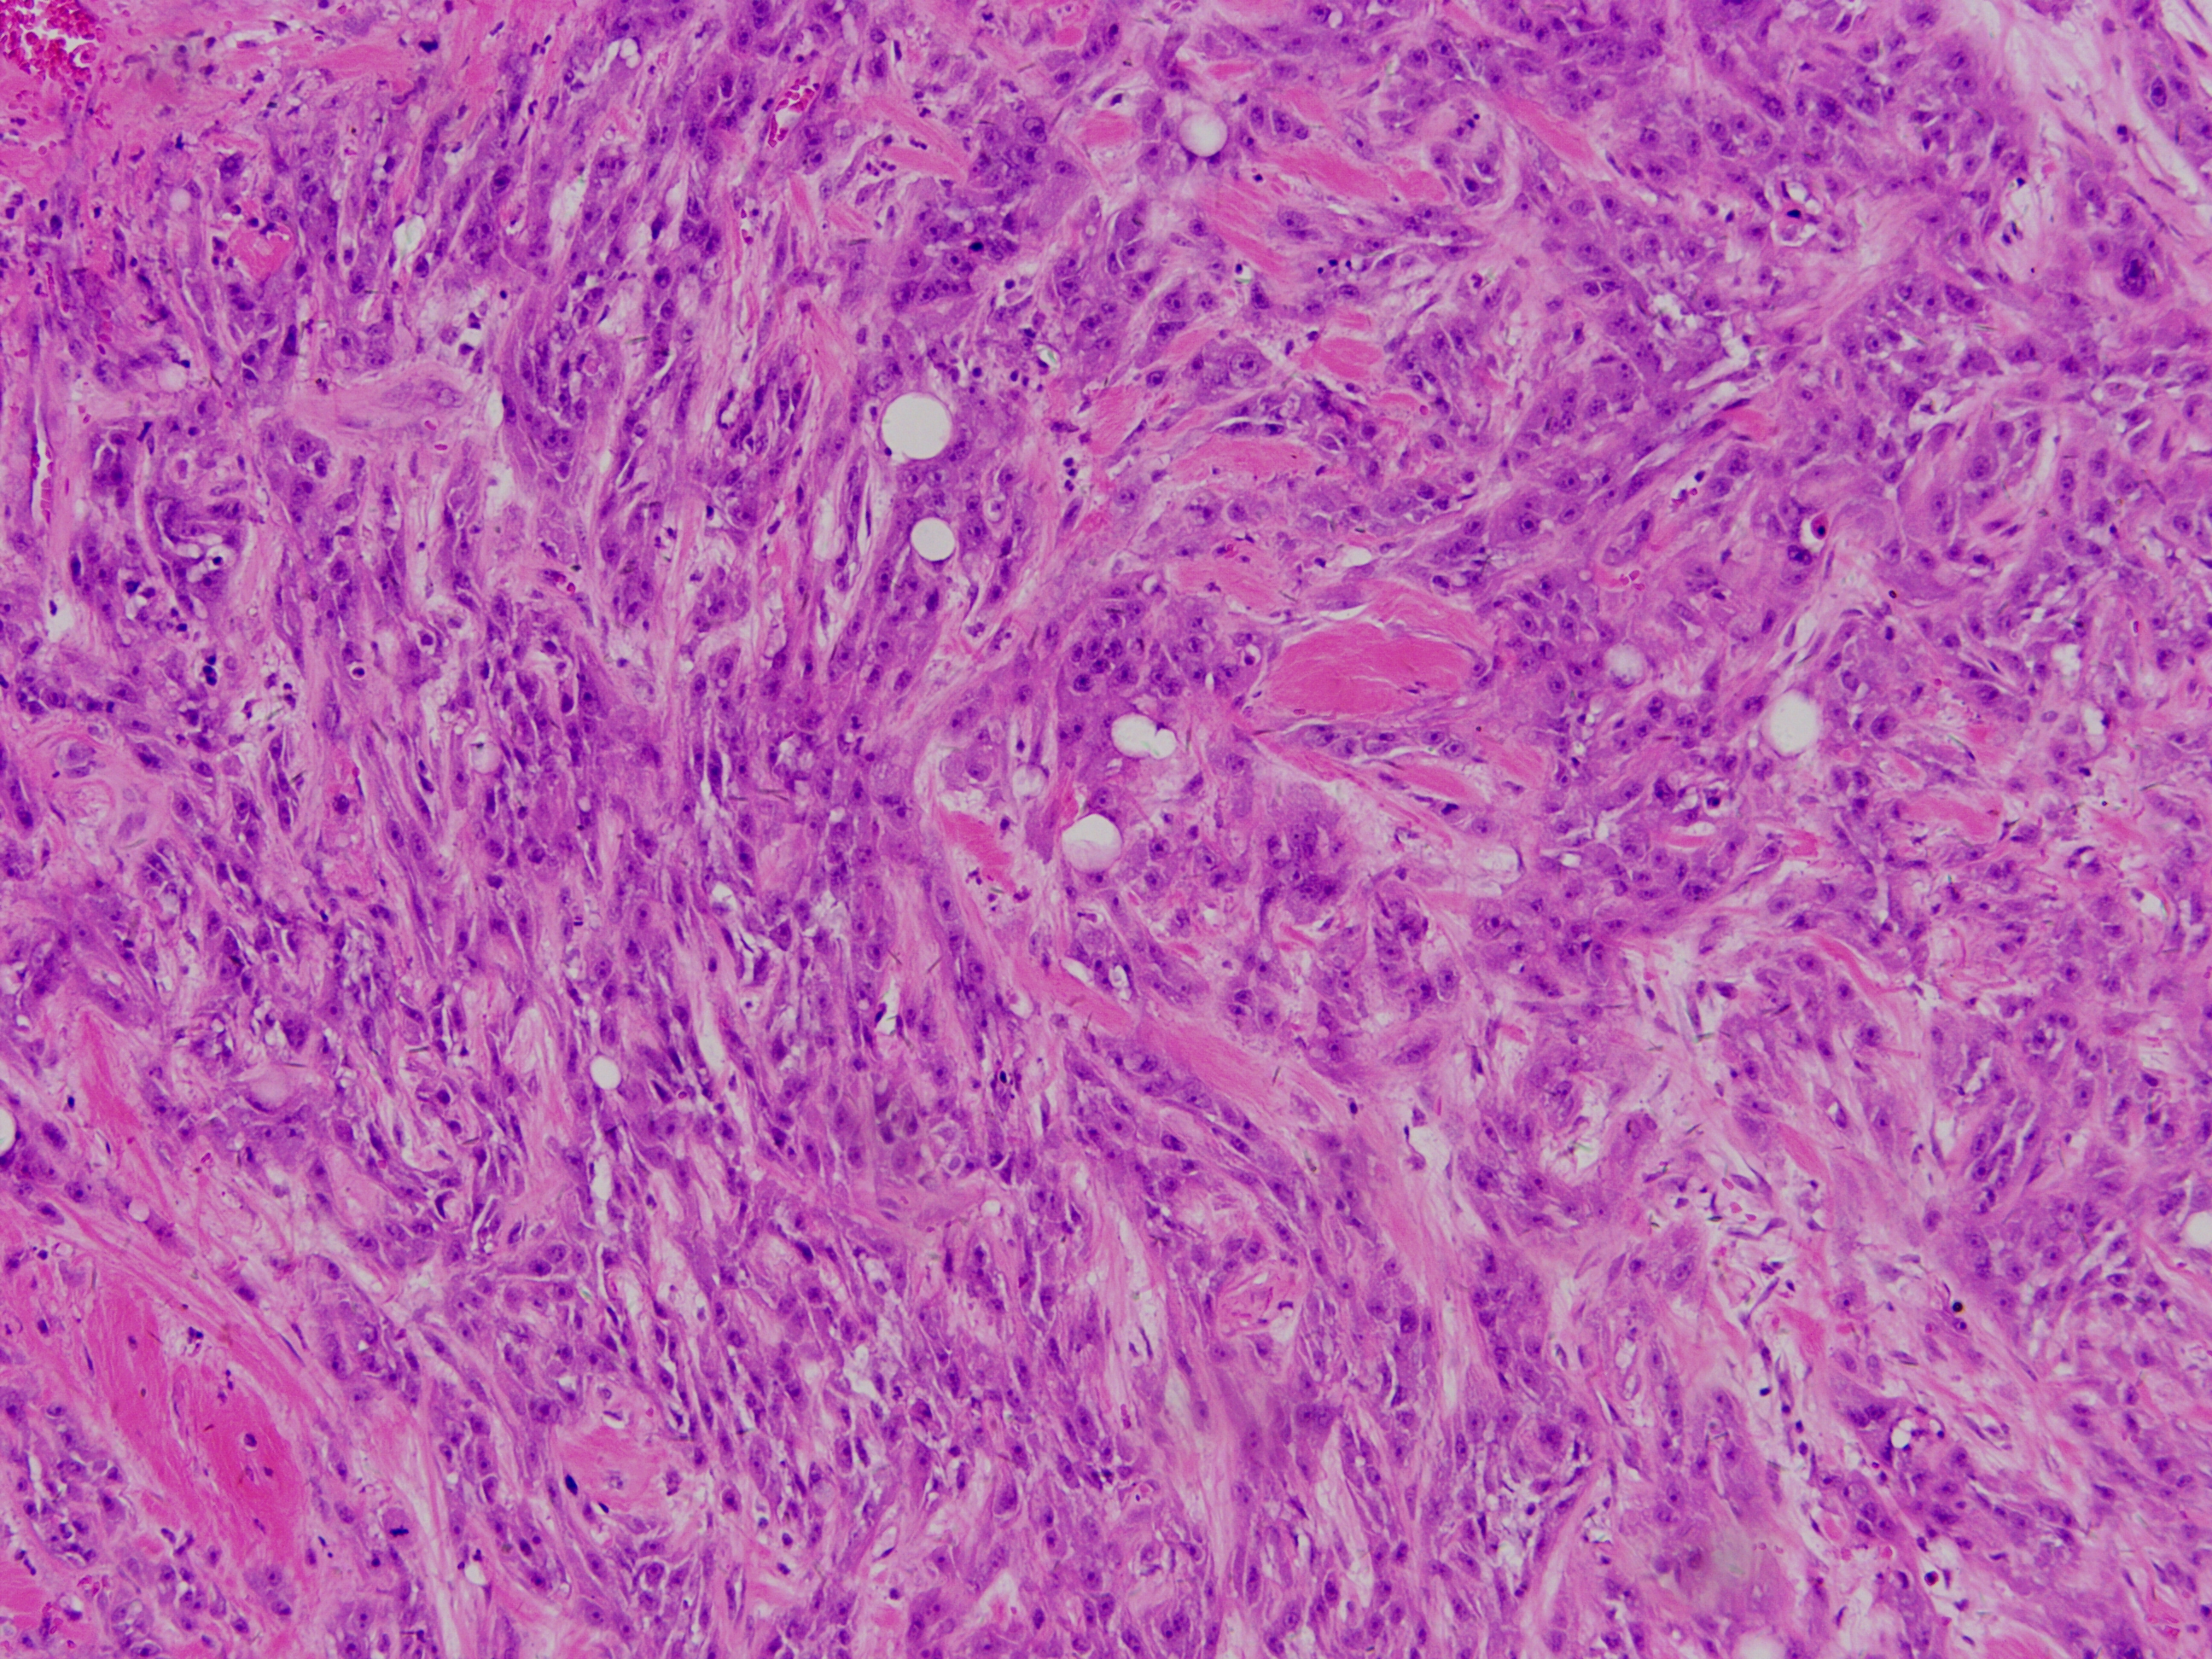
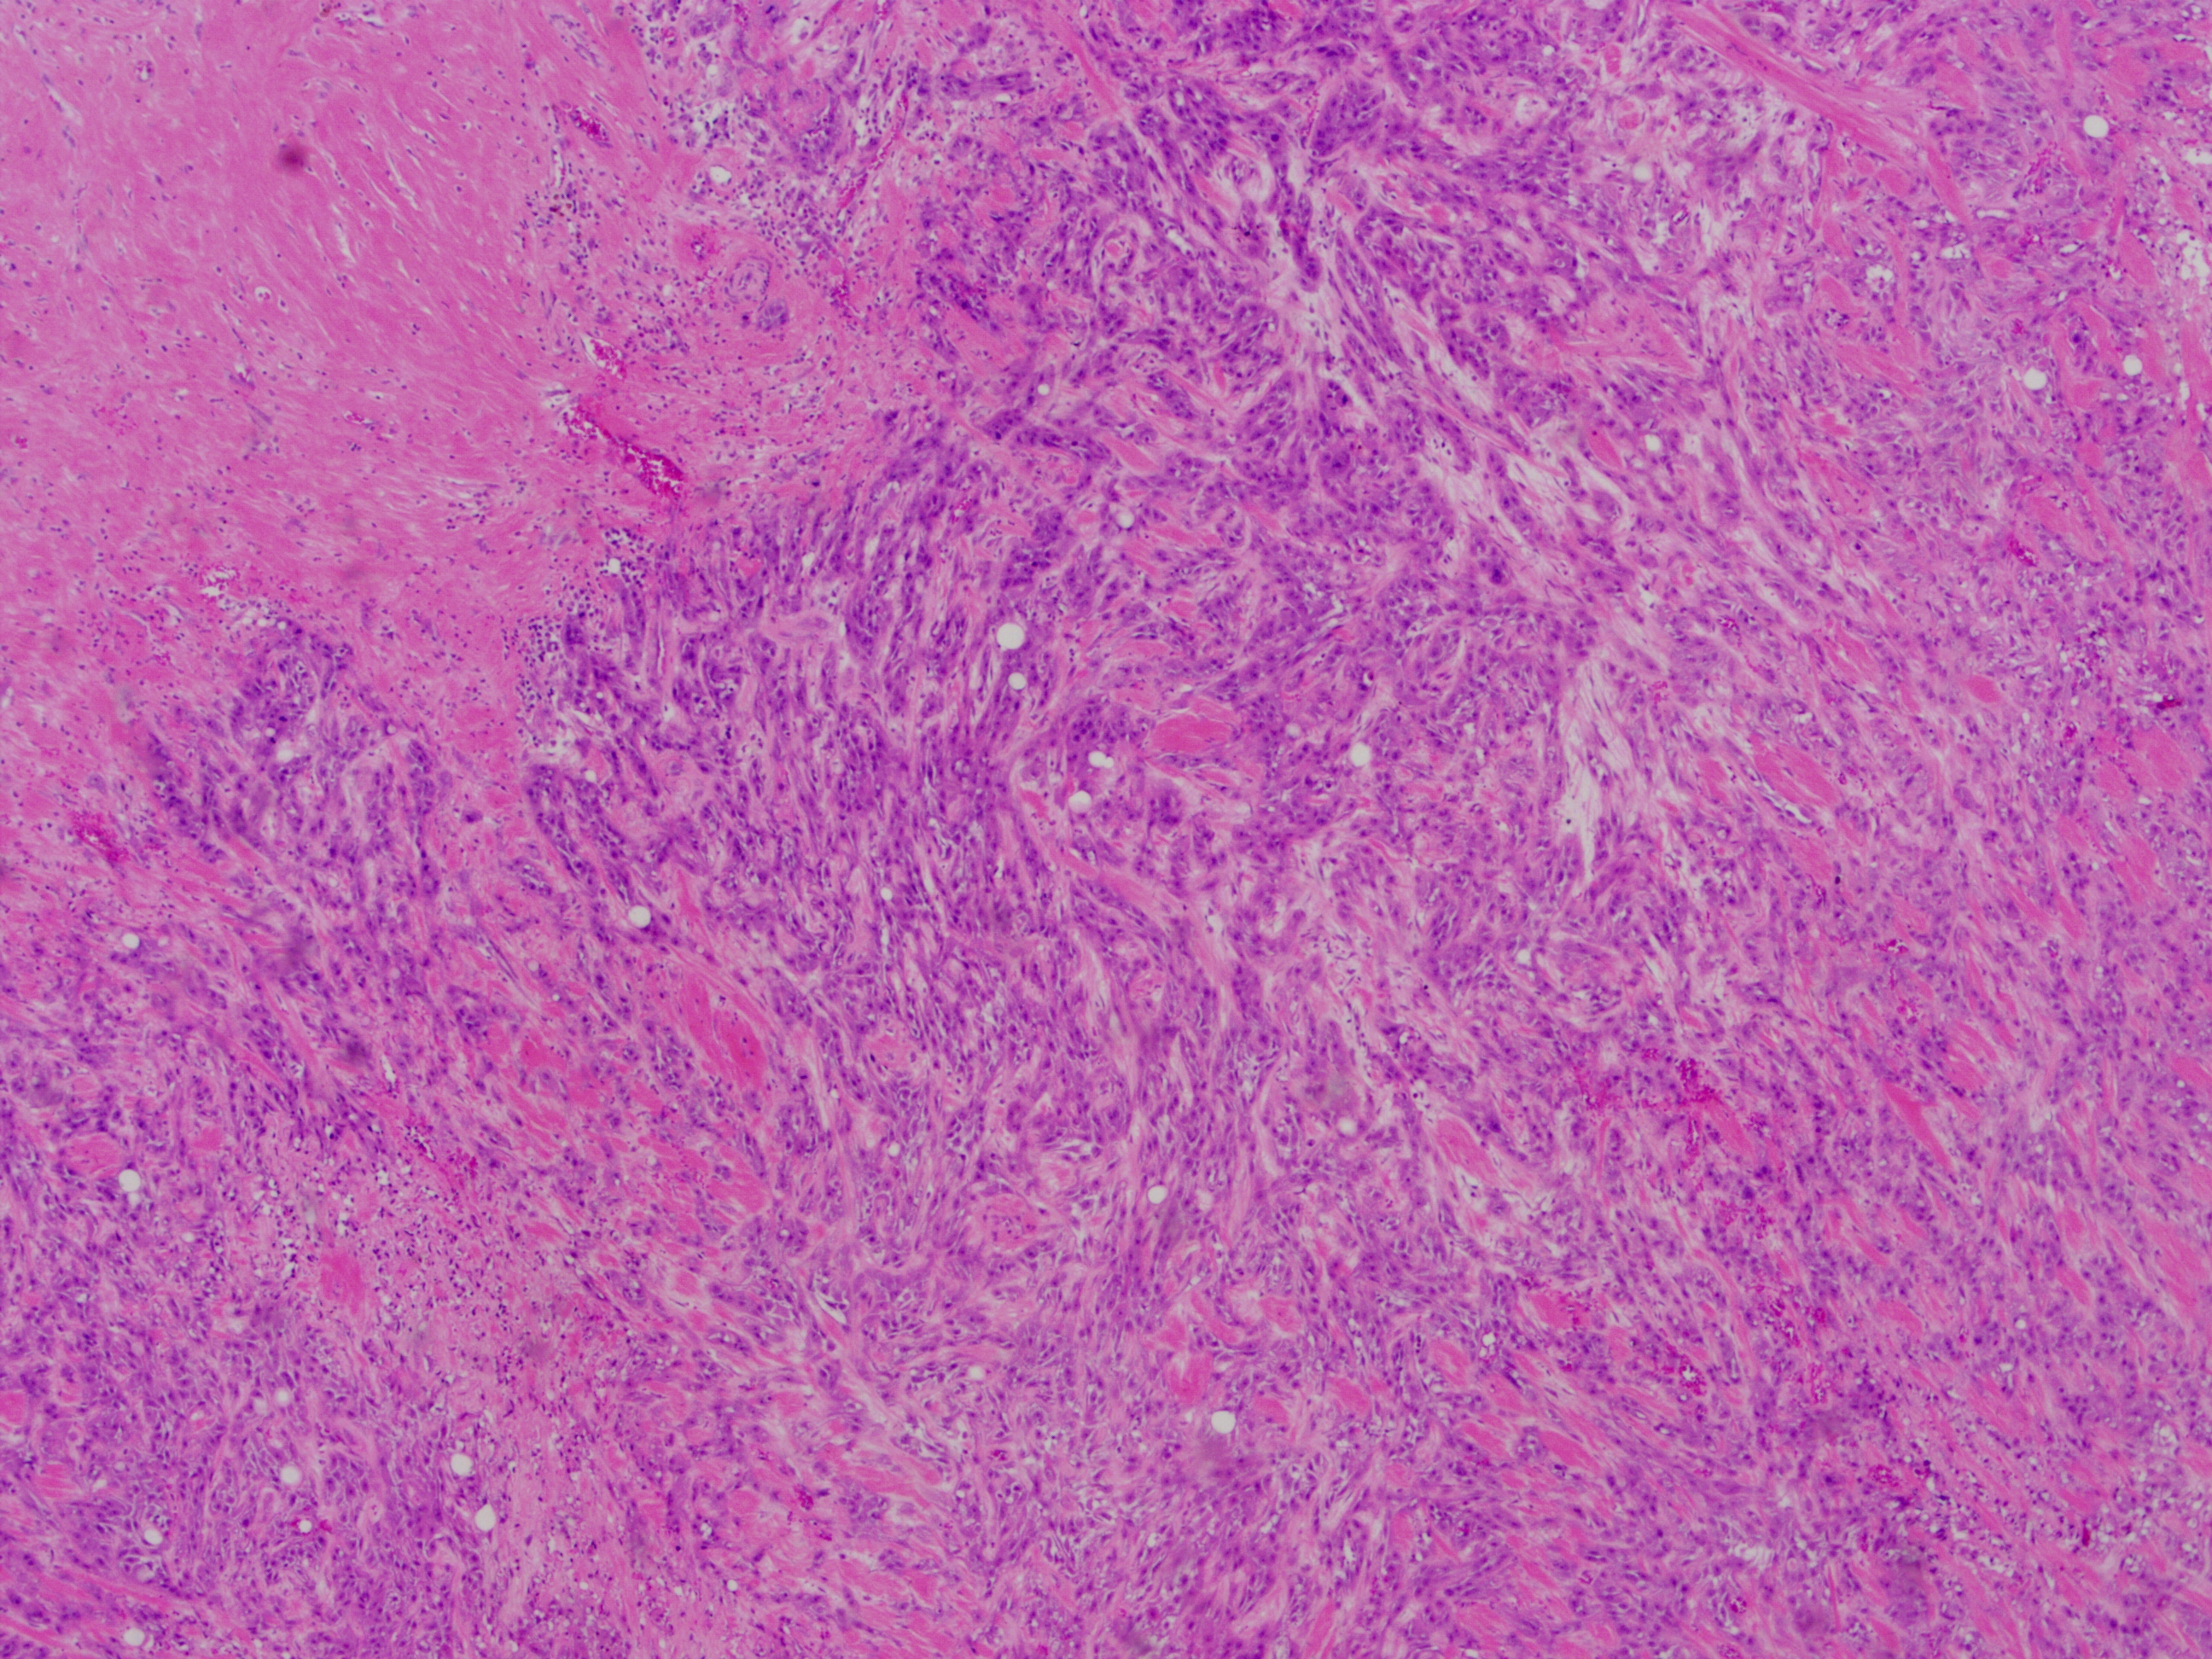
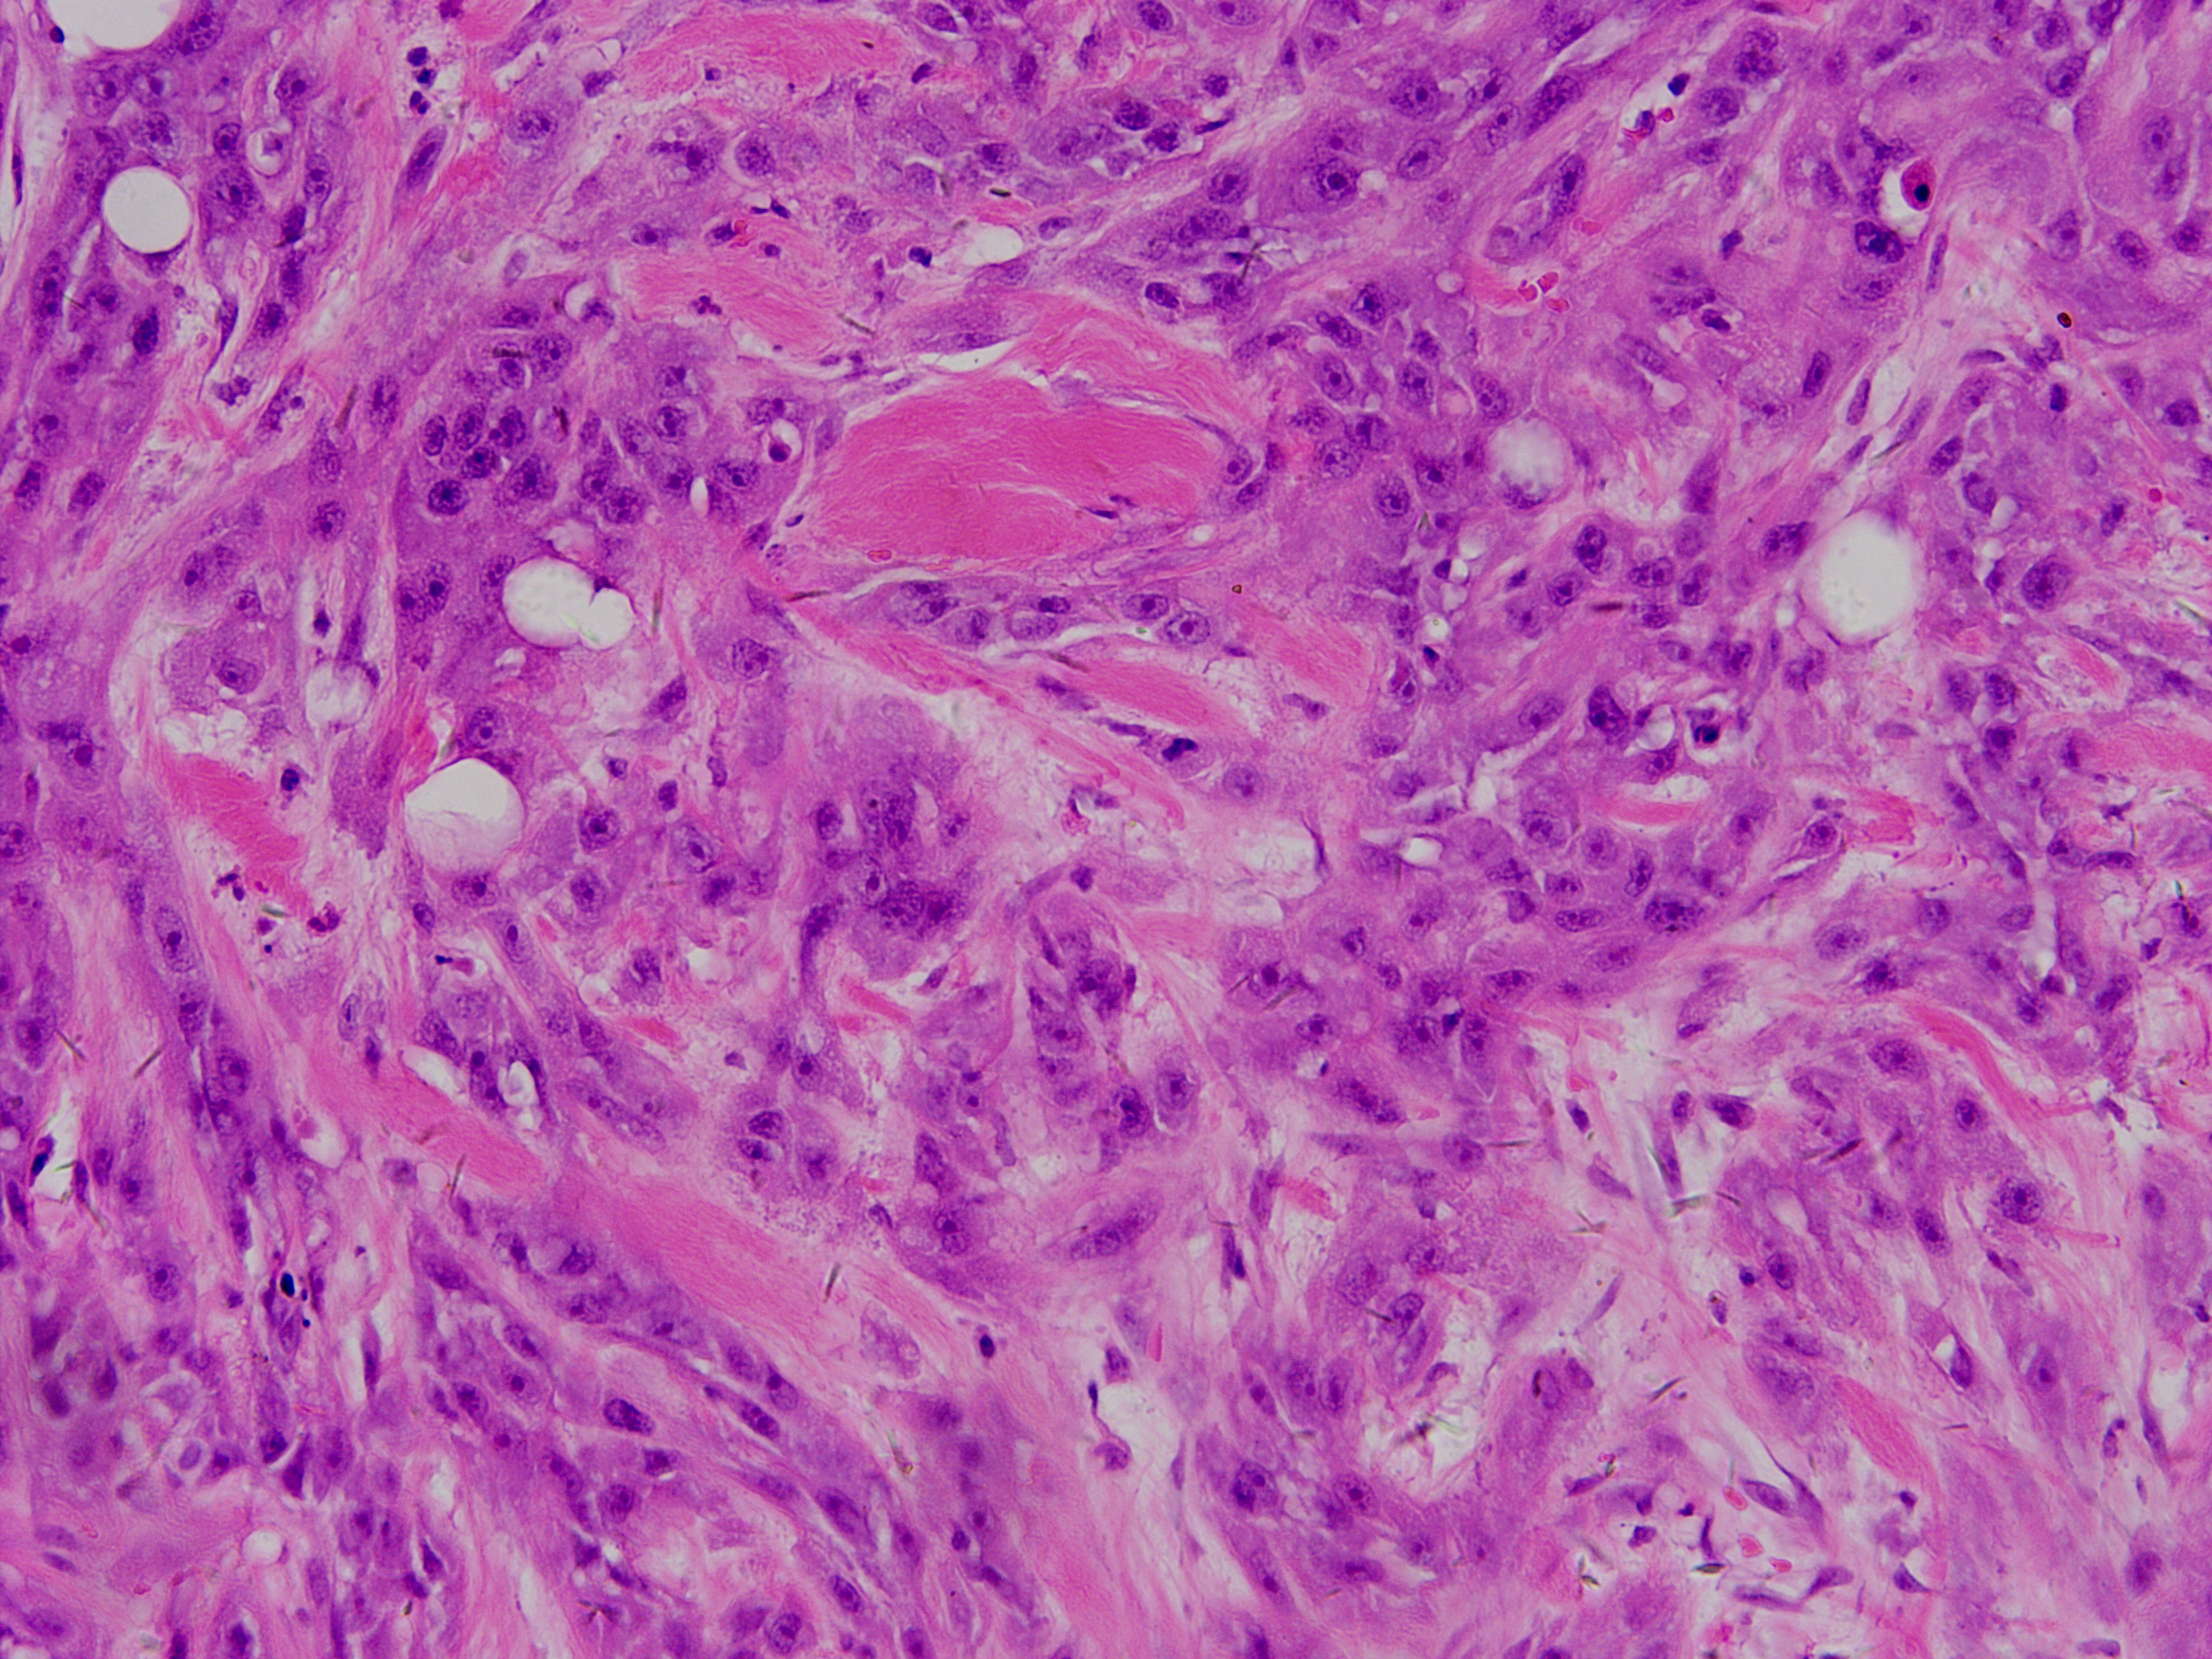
Histology of a lesion of the gingiva or jaw (H&E). The pathologist photographed the central part of the tumor at original magnifications of x100, x40 and x200, in that order.
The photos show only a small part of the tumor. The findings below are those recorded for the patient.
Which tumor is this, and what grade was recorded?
Oral squamous cell carcinoma, poorly differentiated.
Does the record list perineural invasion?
Yes, this was recorded.
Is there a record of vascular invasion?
No, none was recorded.
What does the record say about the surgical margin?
Clear of tumor.